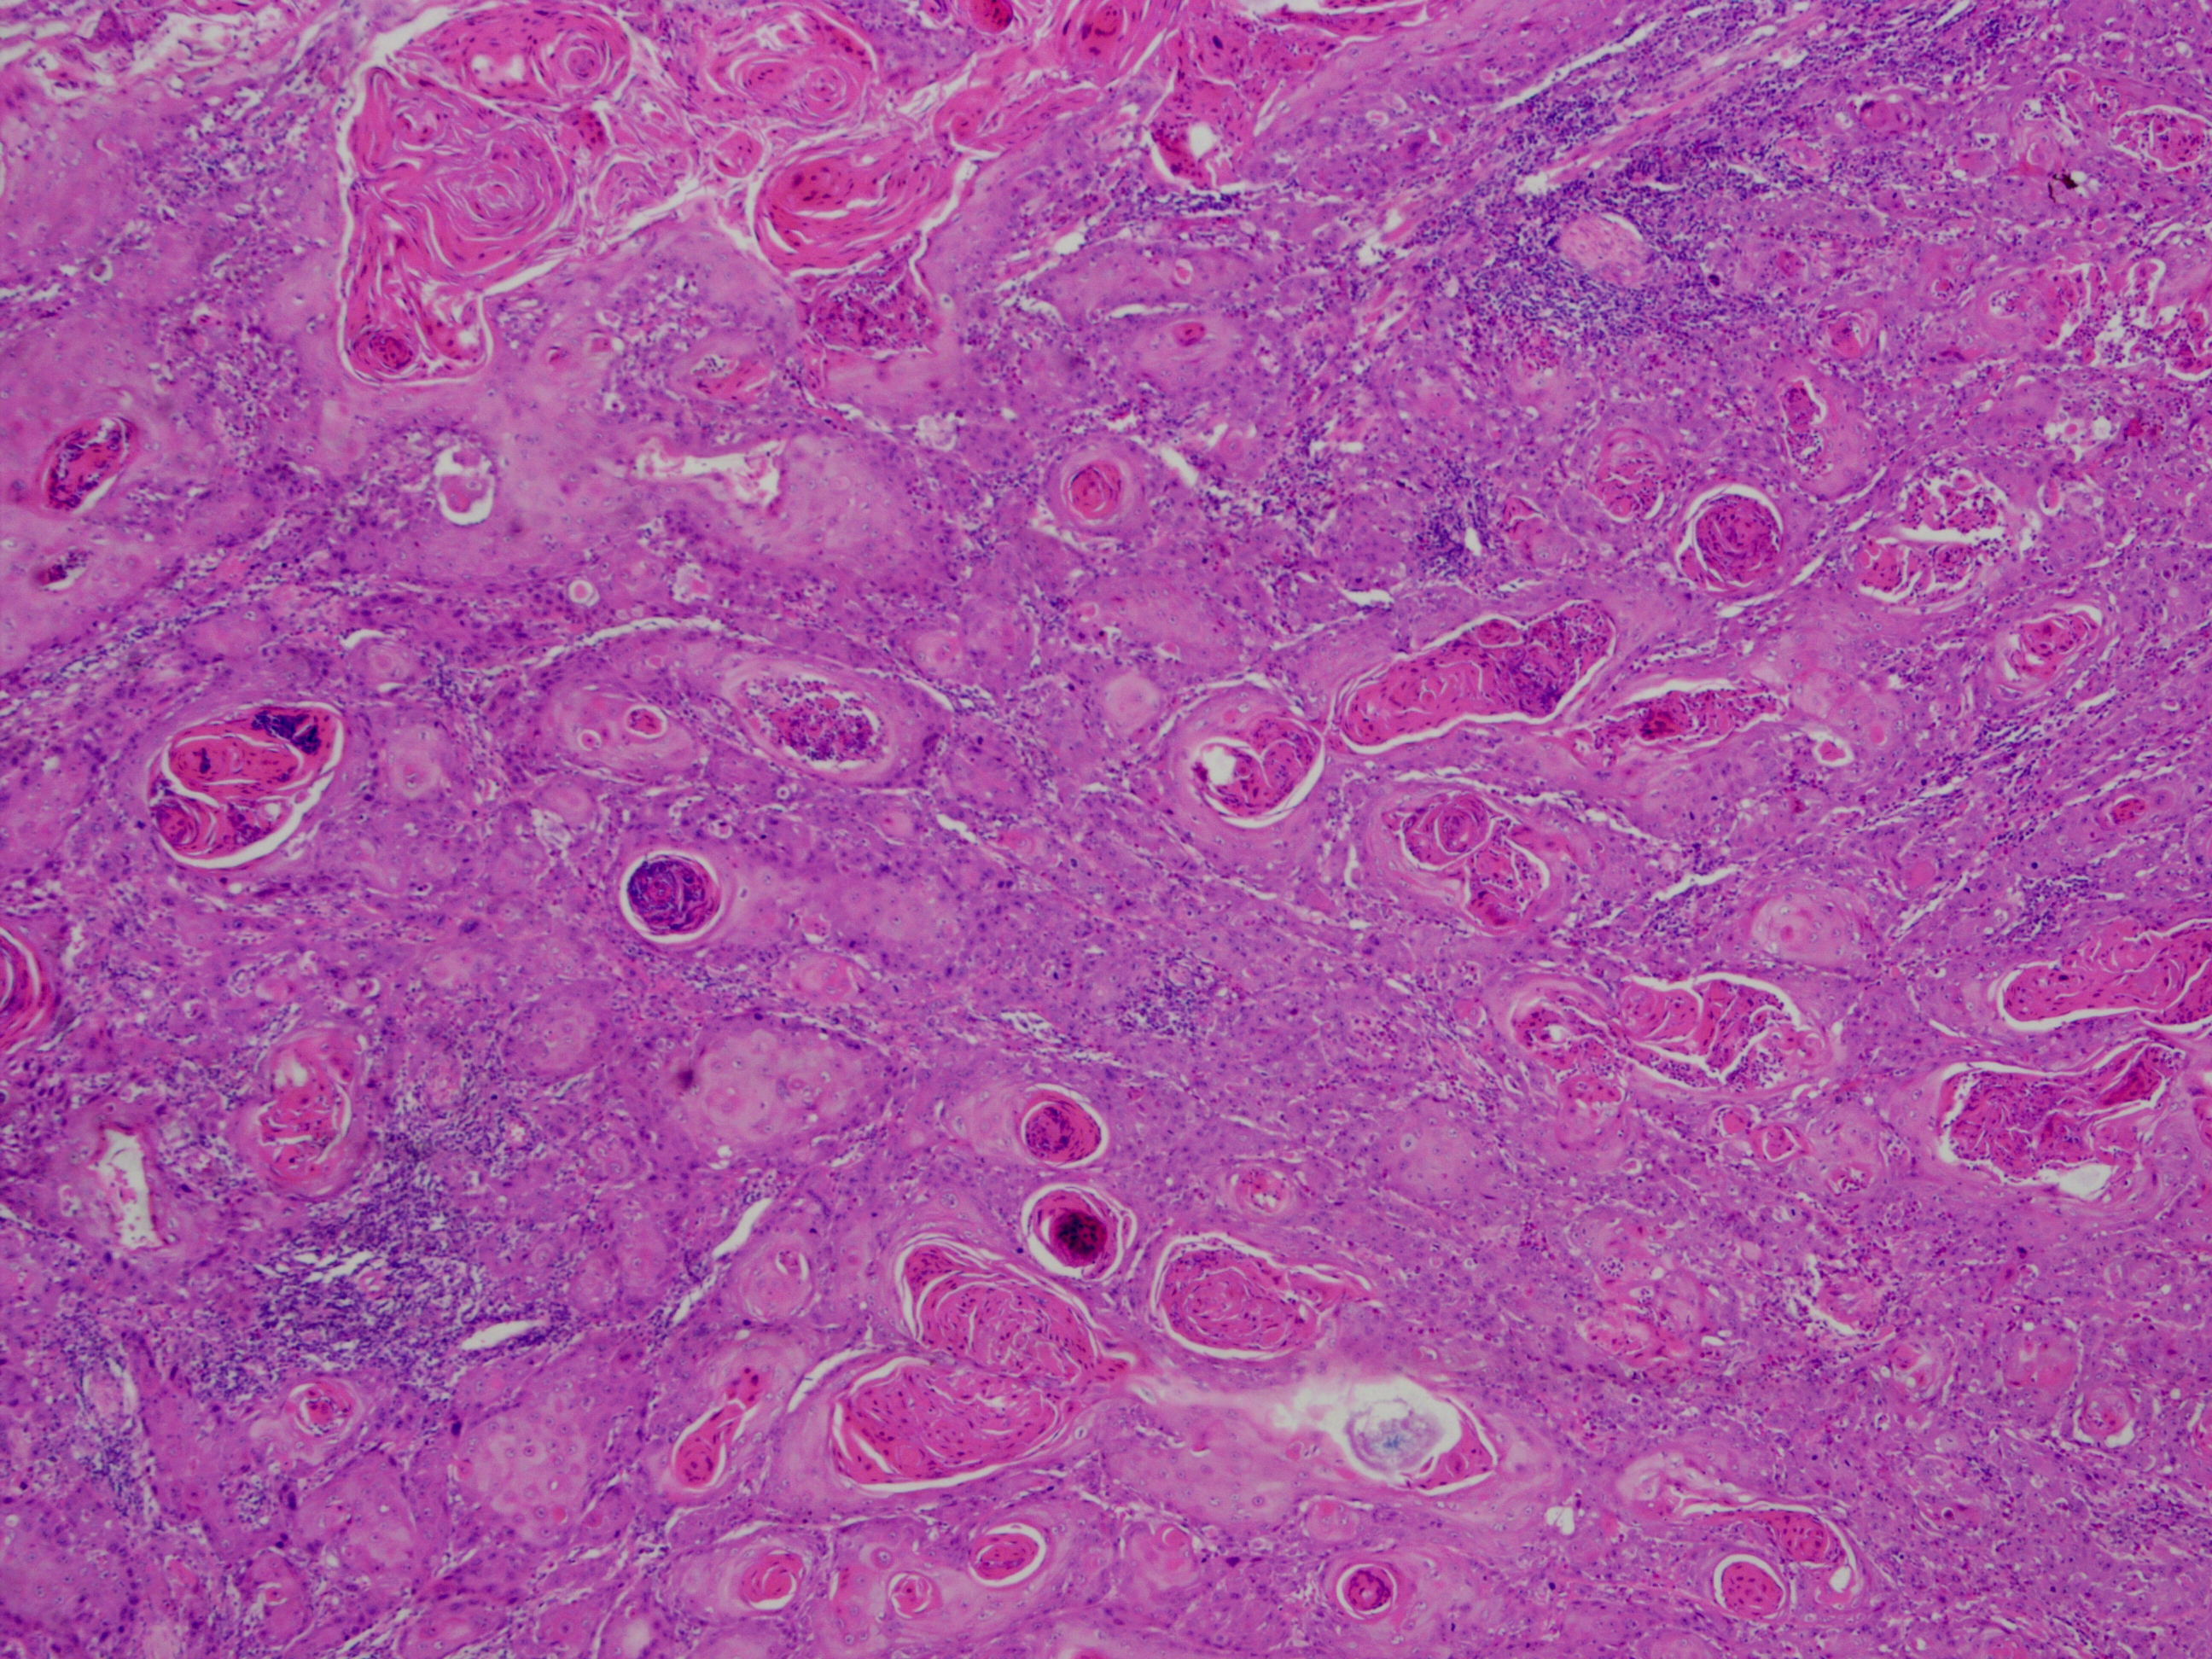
Figure 1. H&E, original magnification ×40.
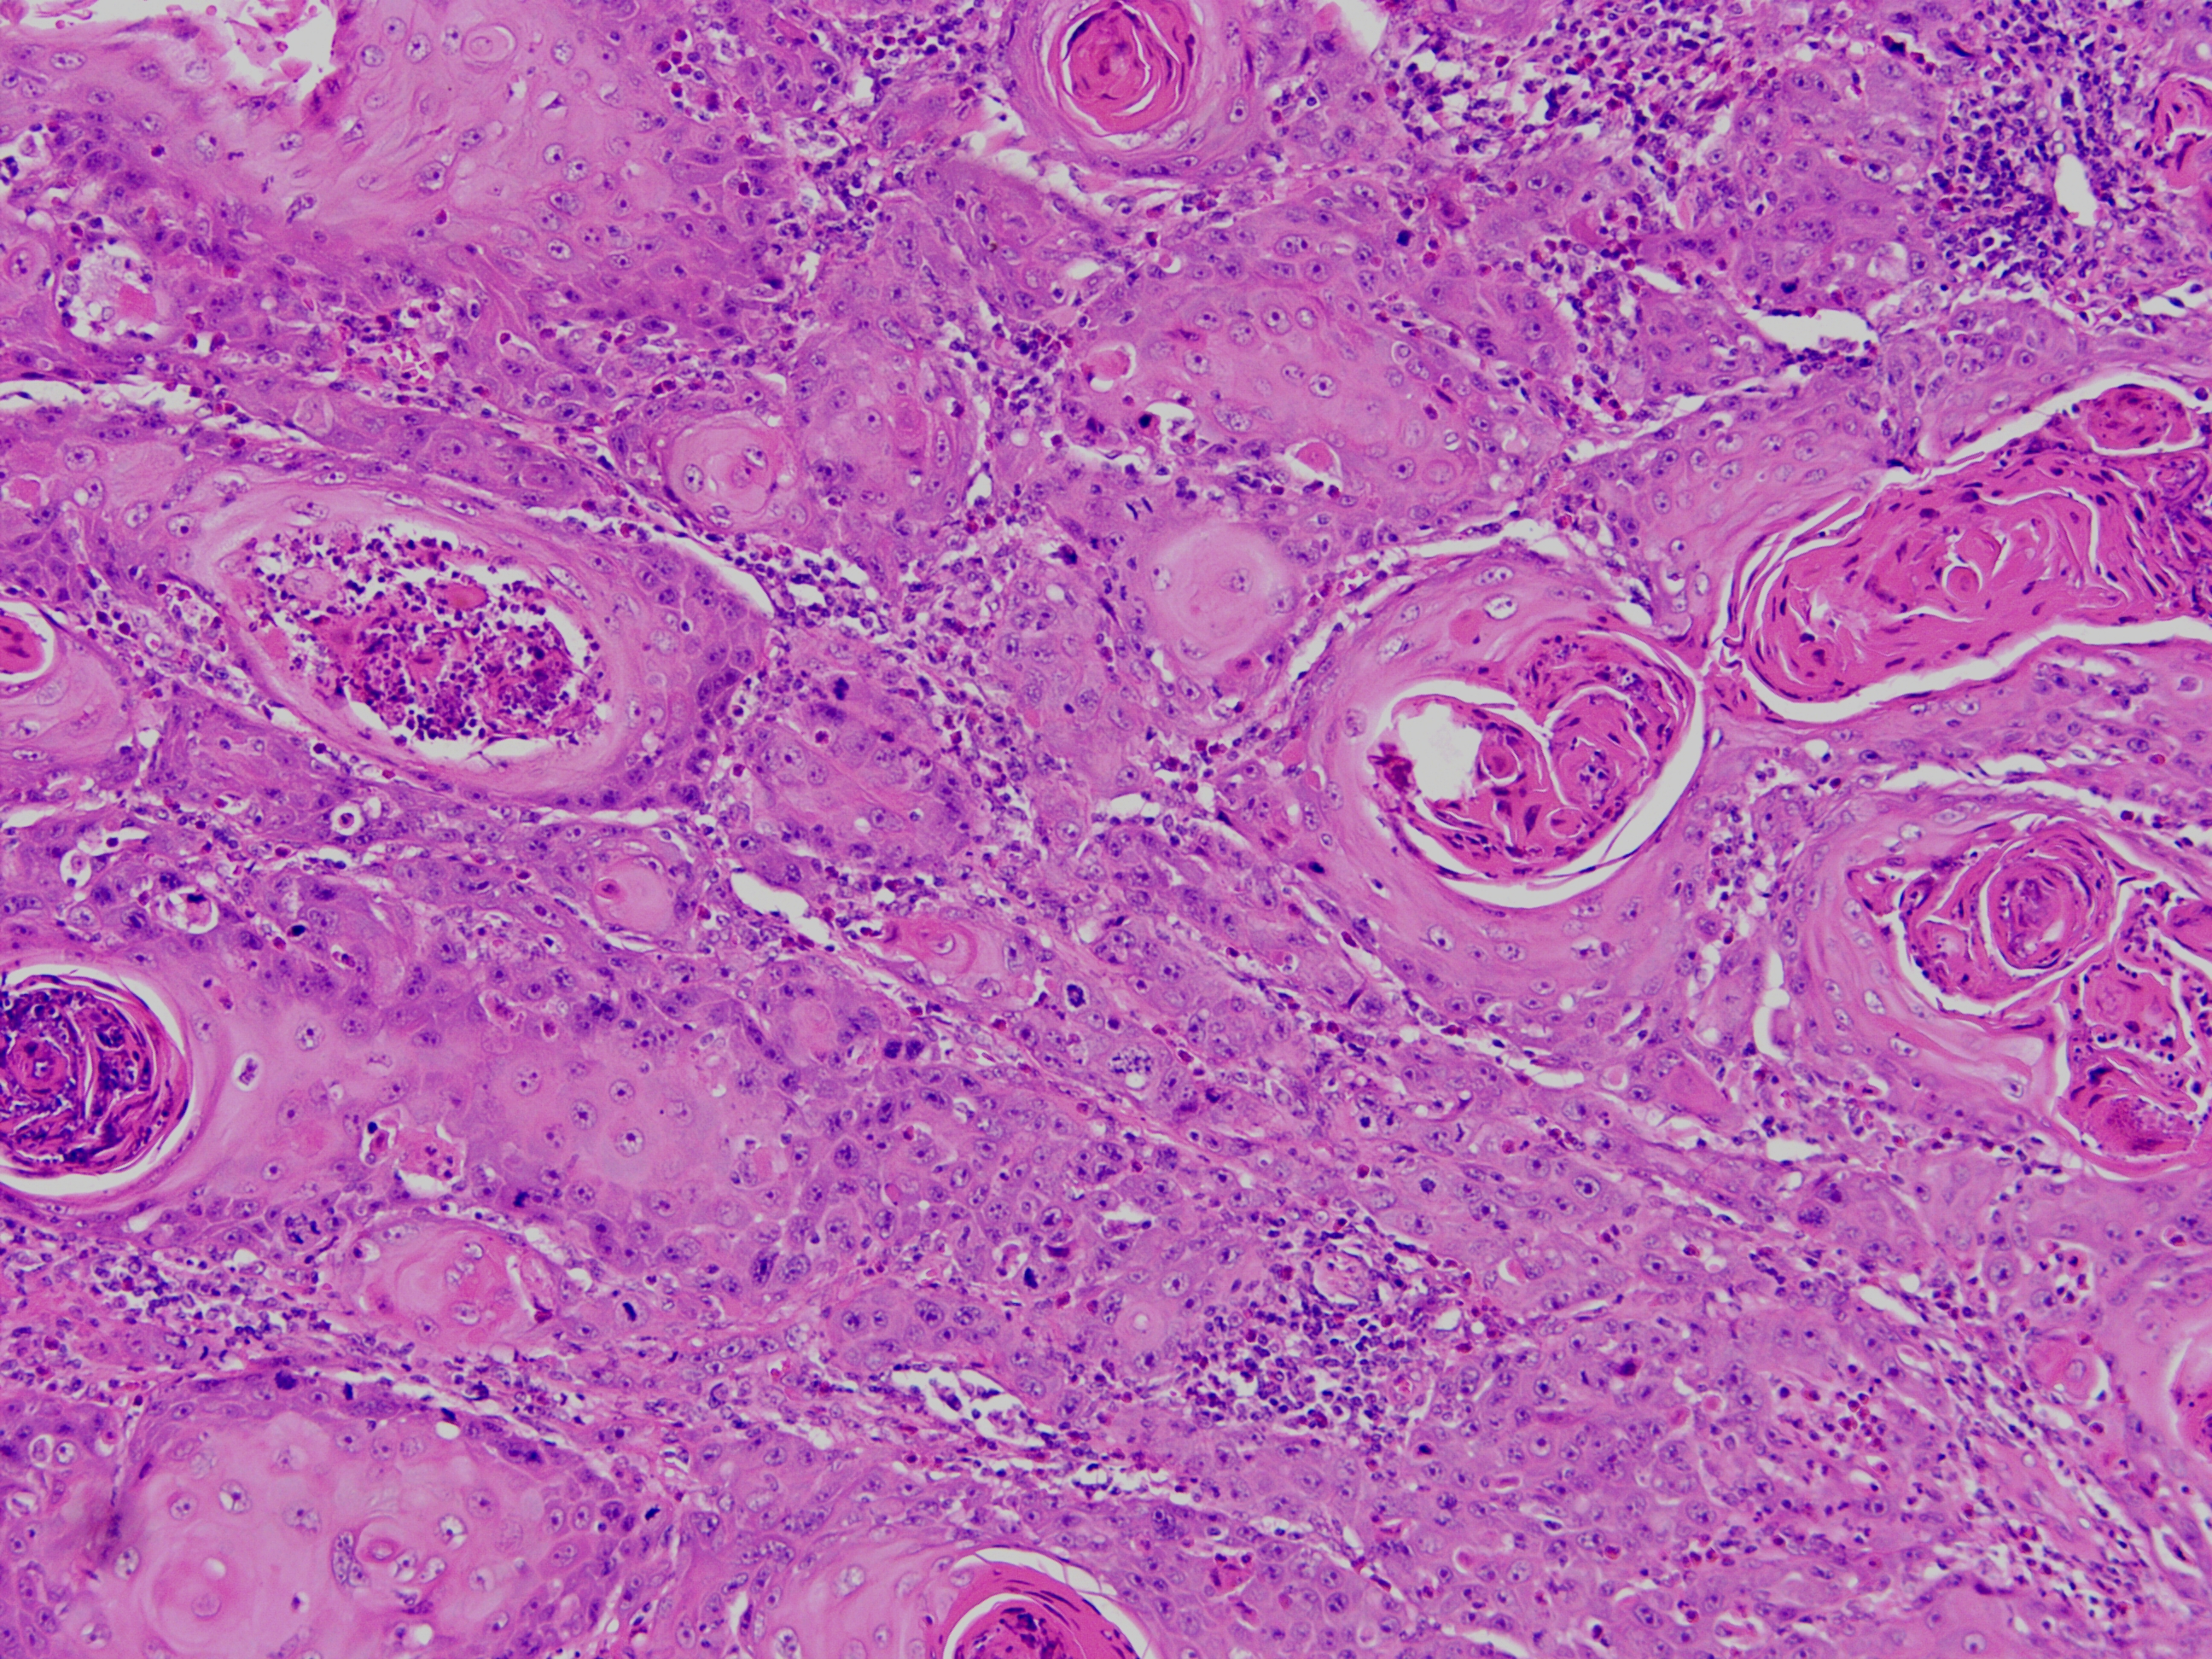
Figure 2. H&E, original magnification ×100.
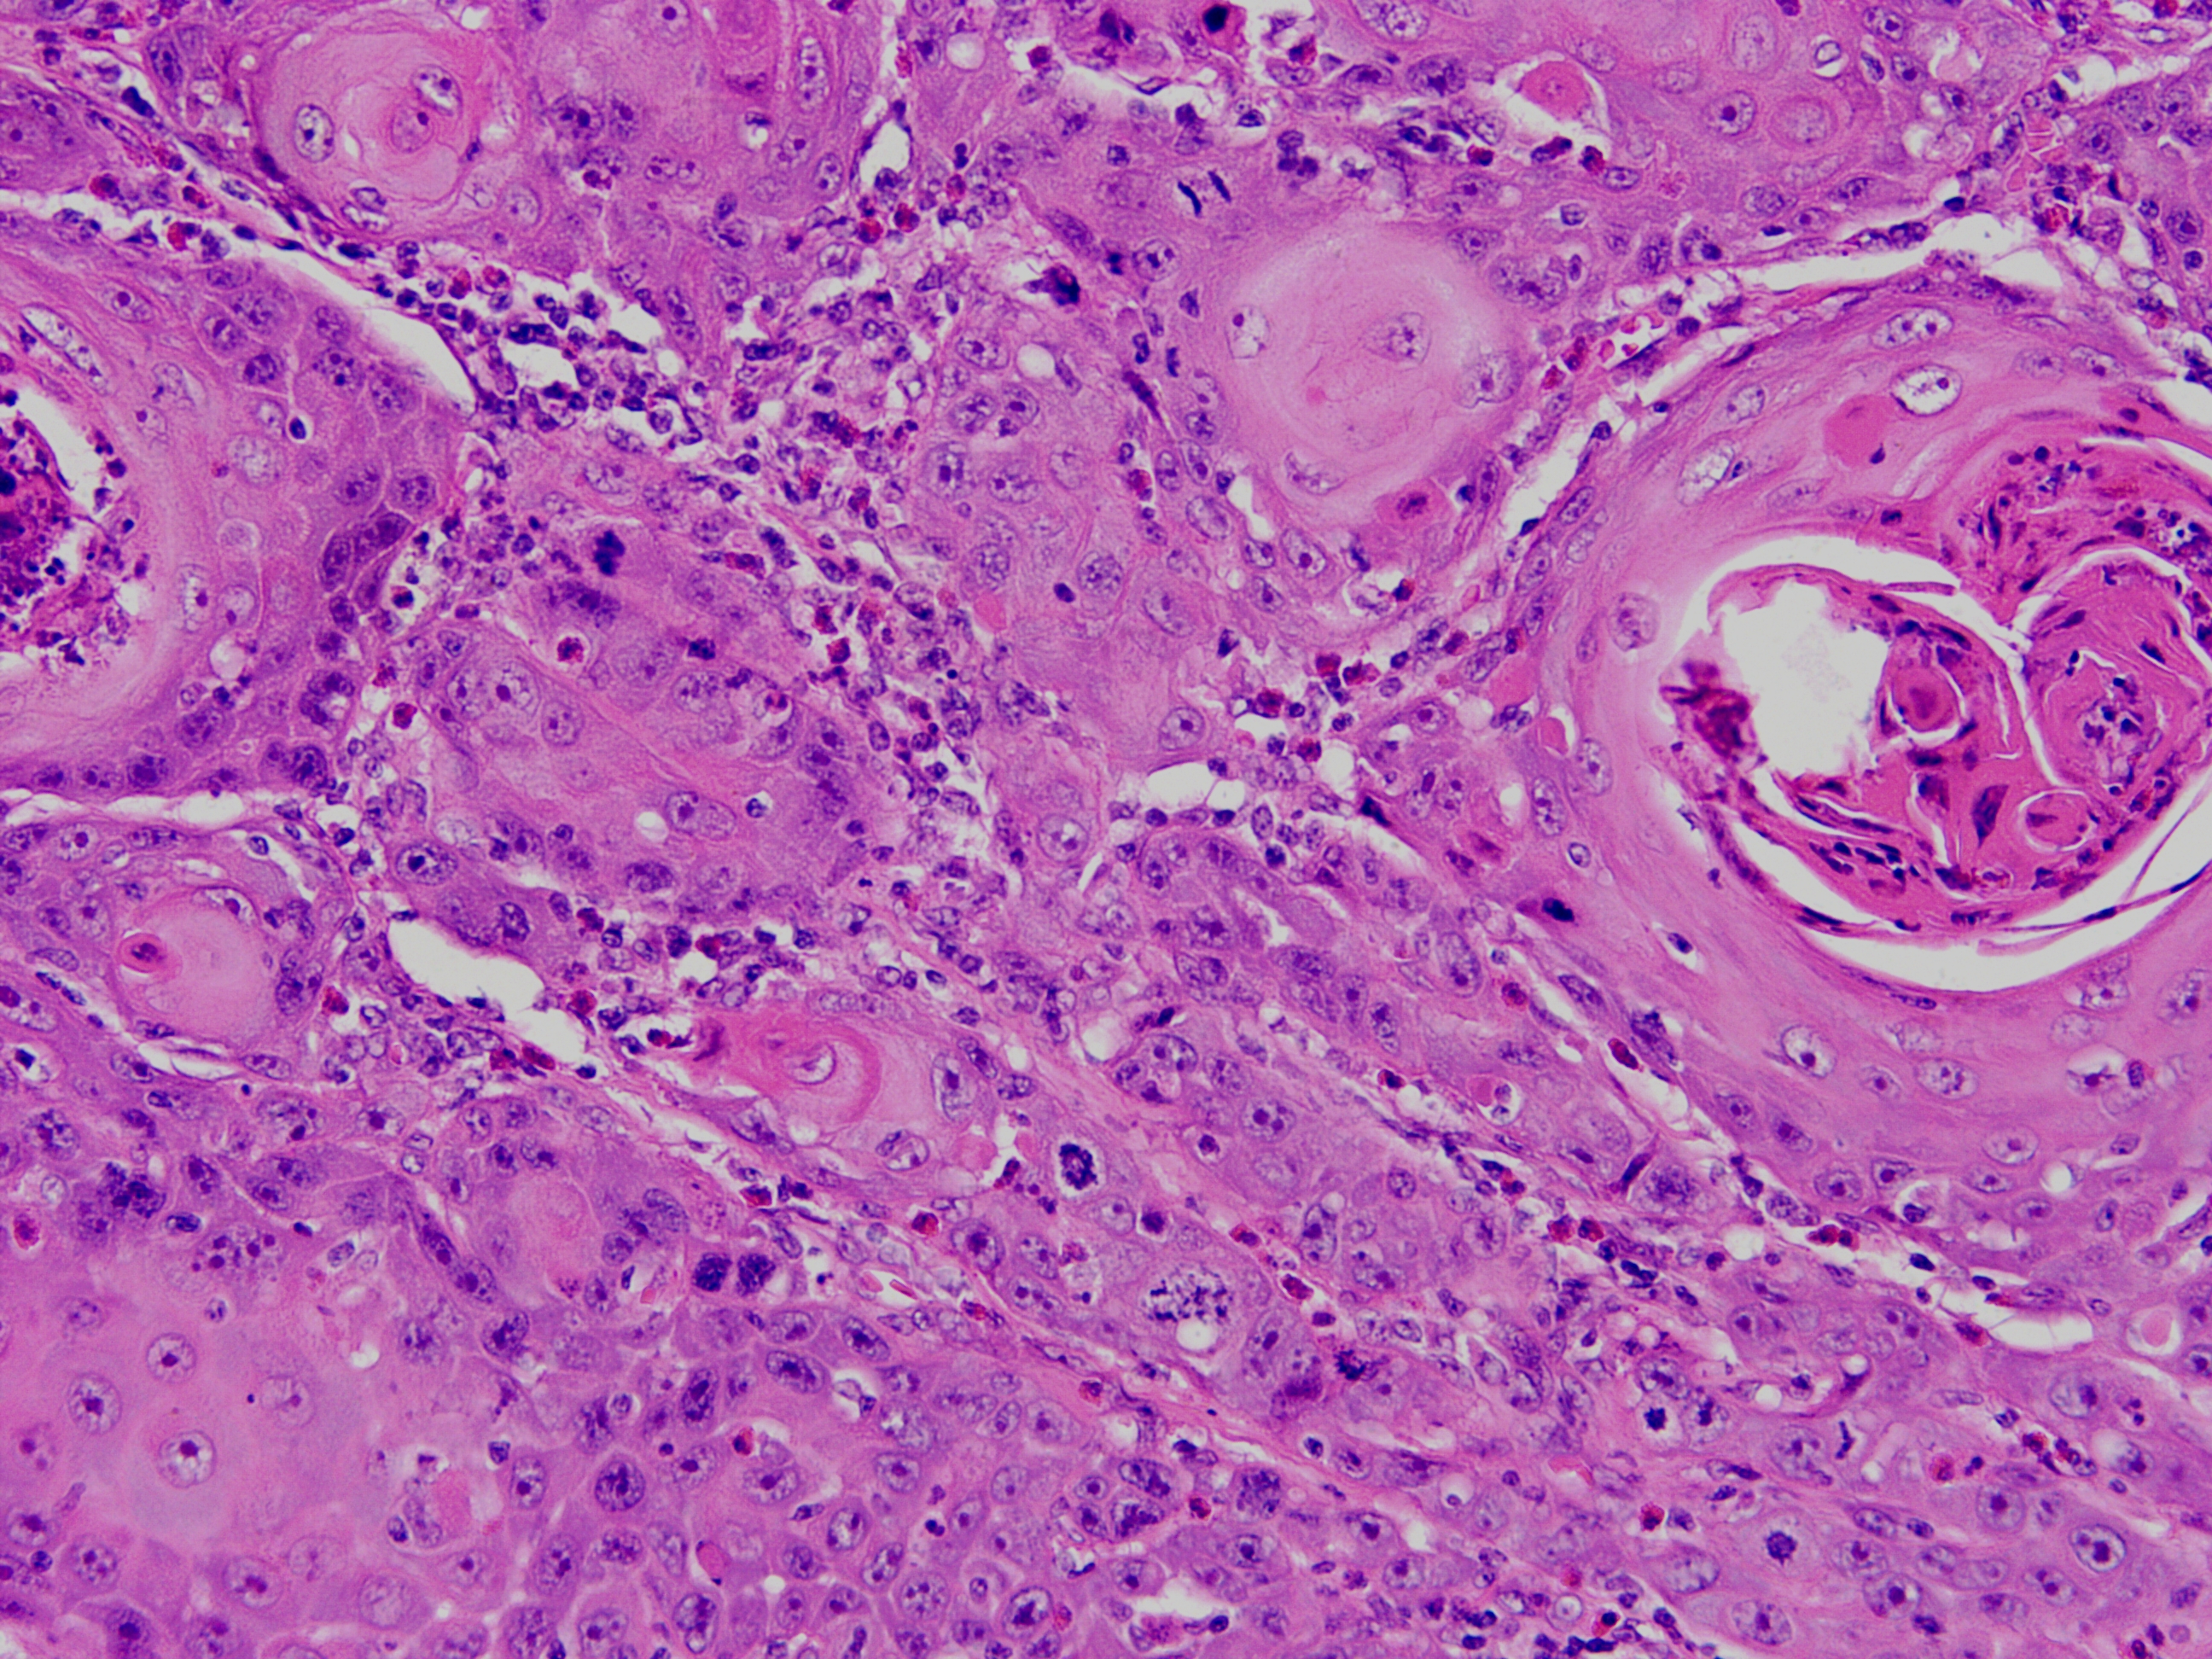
Figure 3. H&E, original magnification ×200.
H&E section from the floor of the mouth showing the tumor core.
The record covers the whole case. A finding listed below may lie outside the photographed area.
Diagnosis: squamous cell carcinoma
Differentiation: moderately differentiated
Vascular invasion: not recorded
Perineural invasion: not recorded
Regional lymph node metastasis: recorded
Resection margin: clear of tumor